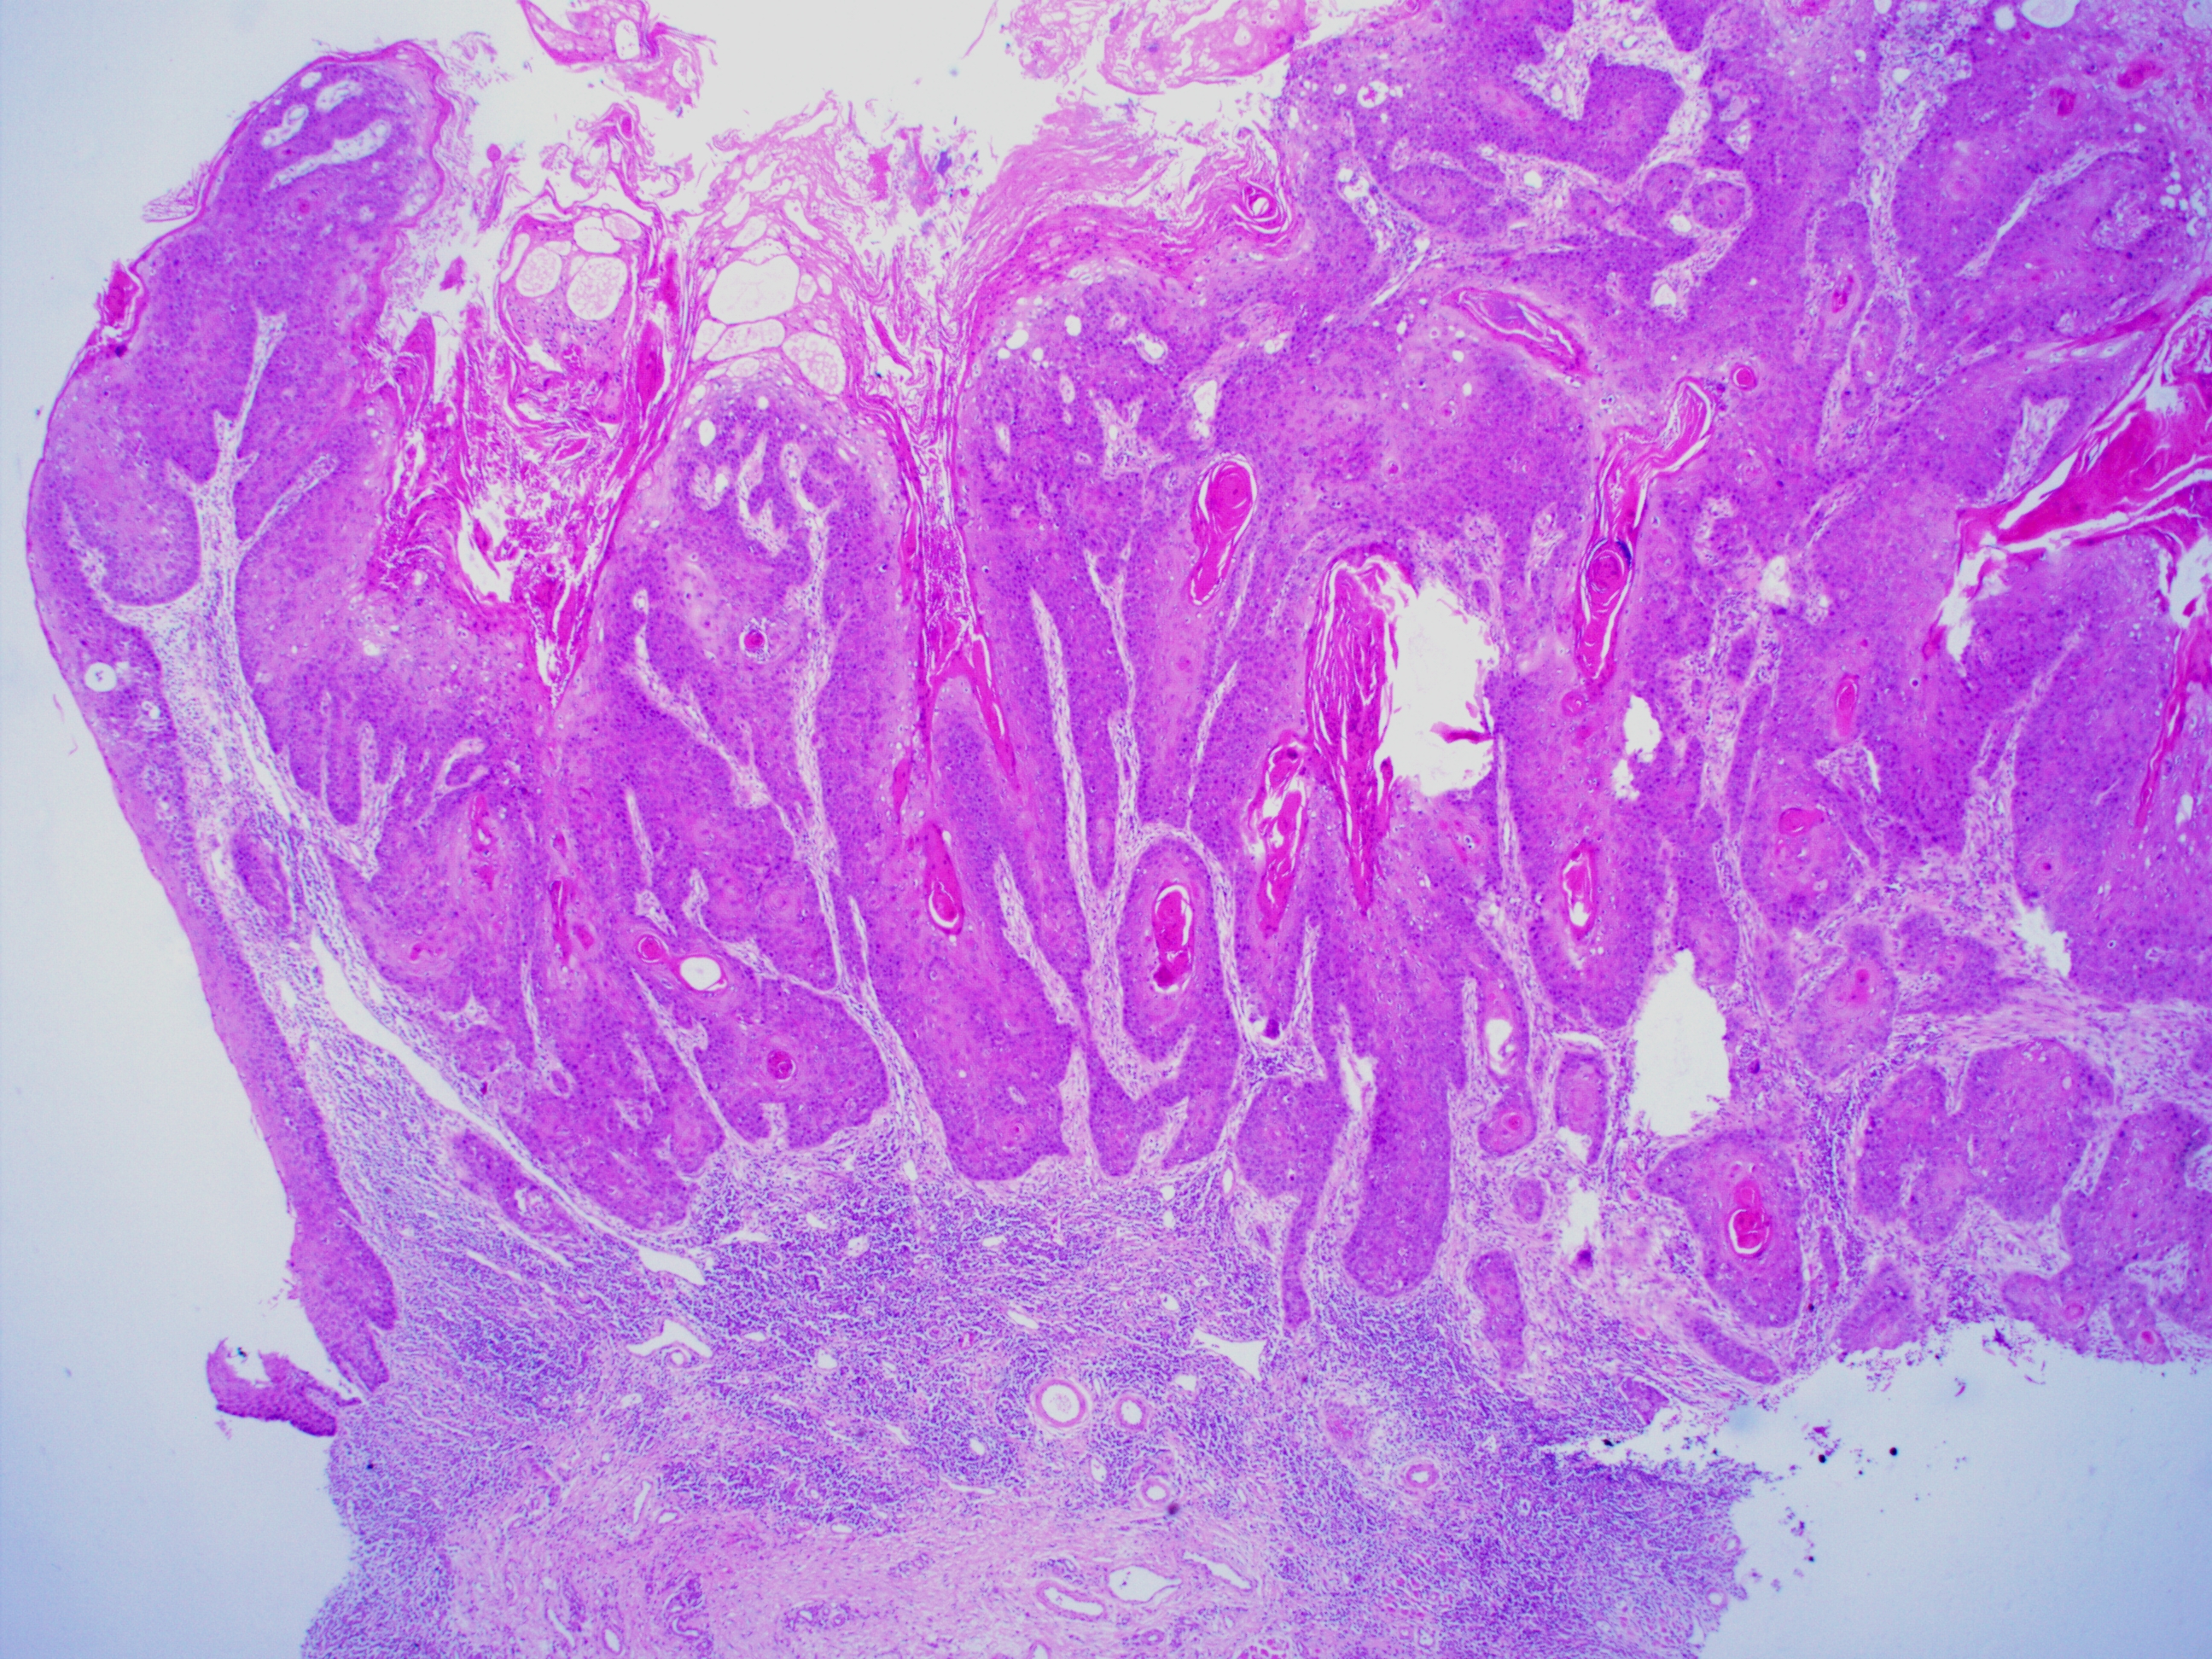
(H&E, 2x objective)
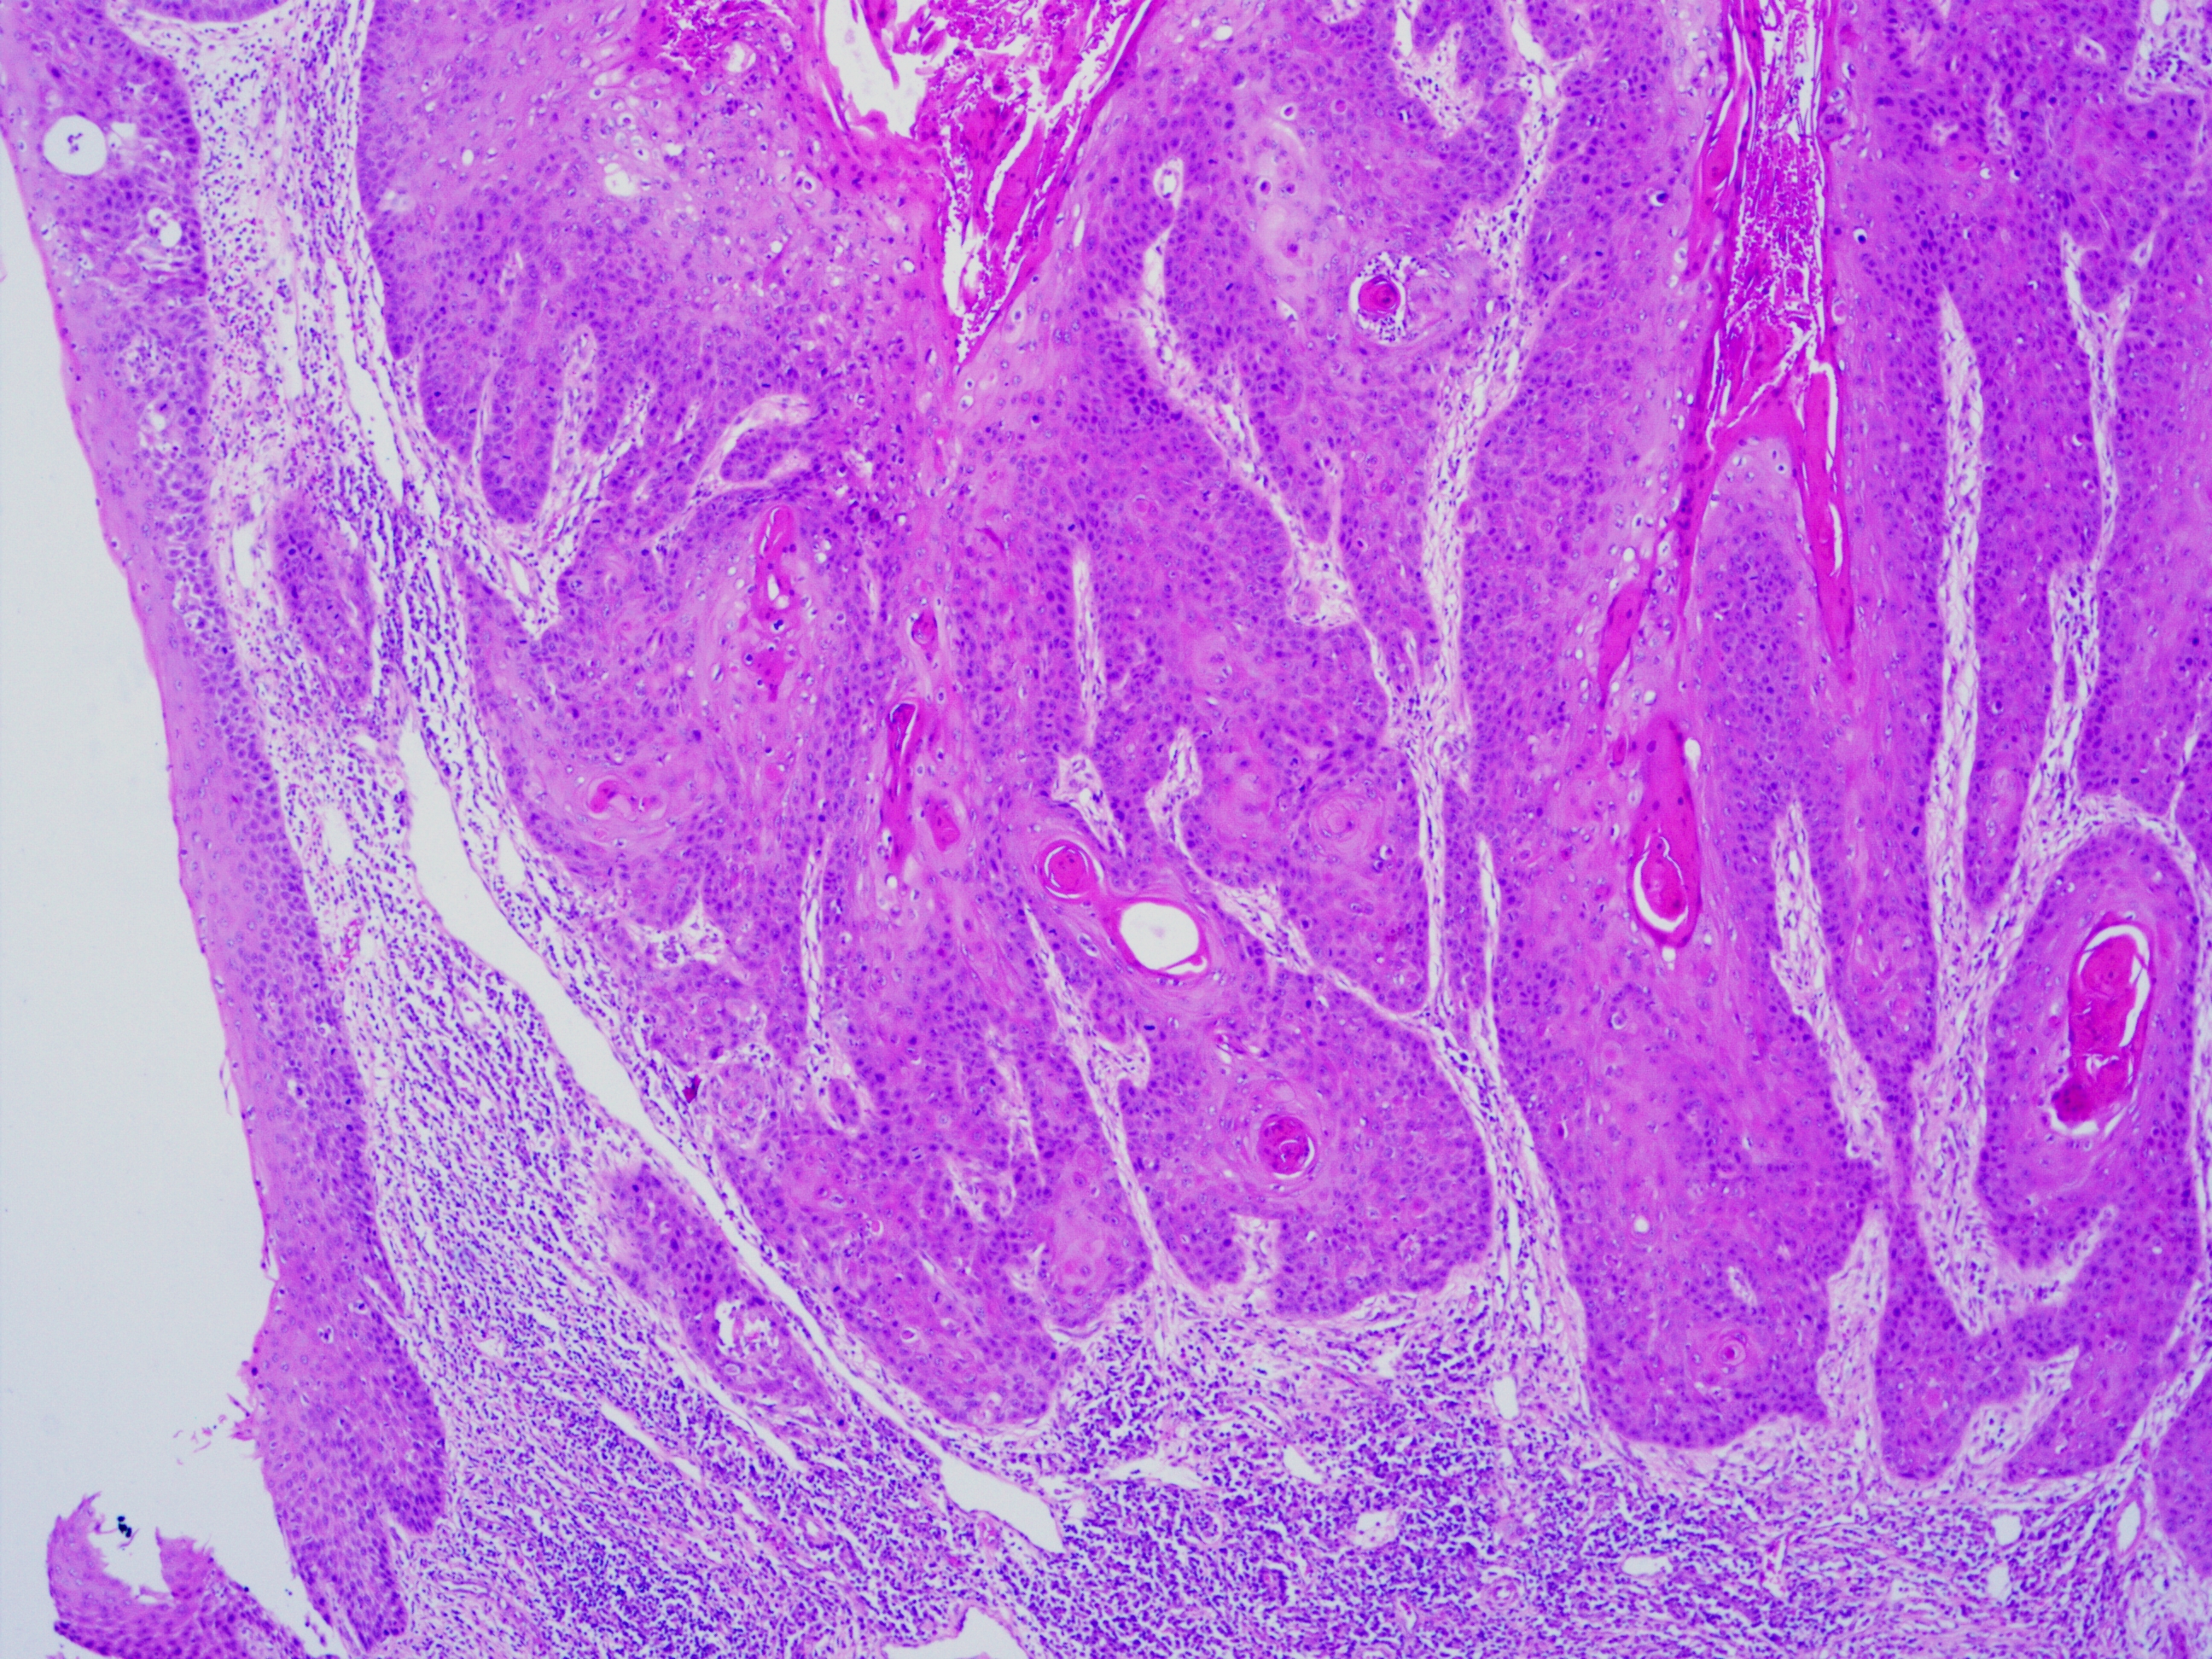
(H&E, 4x objective)
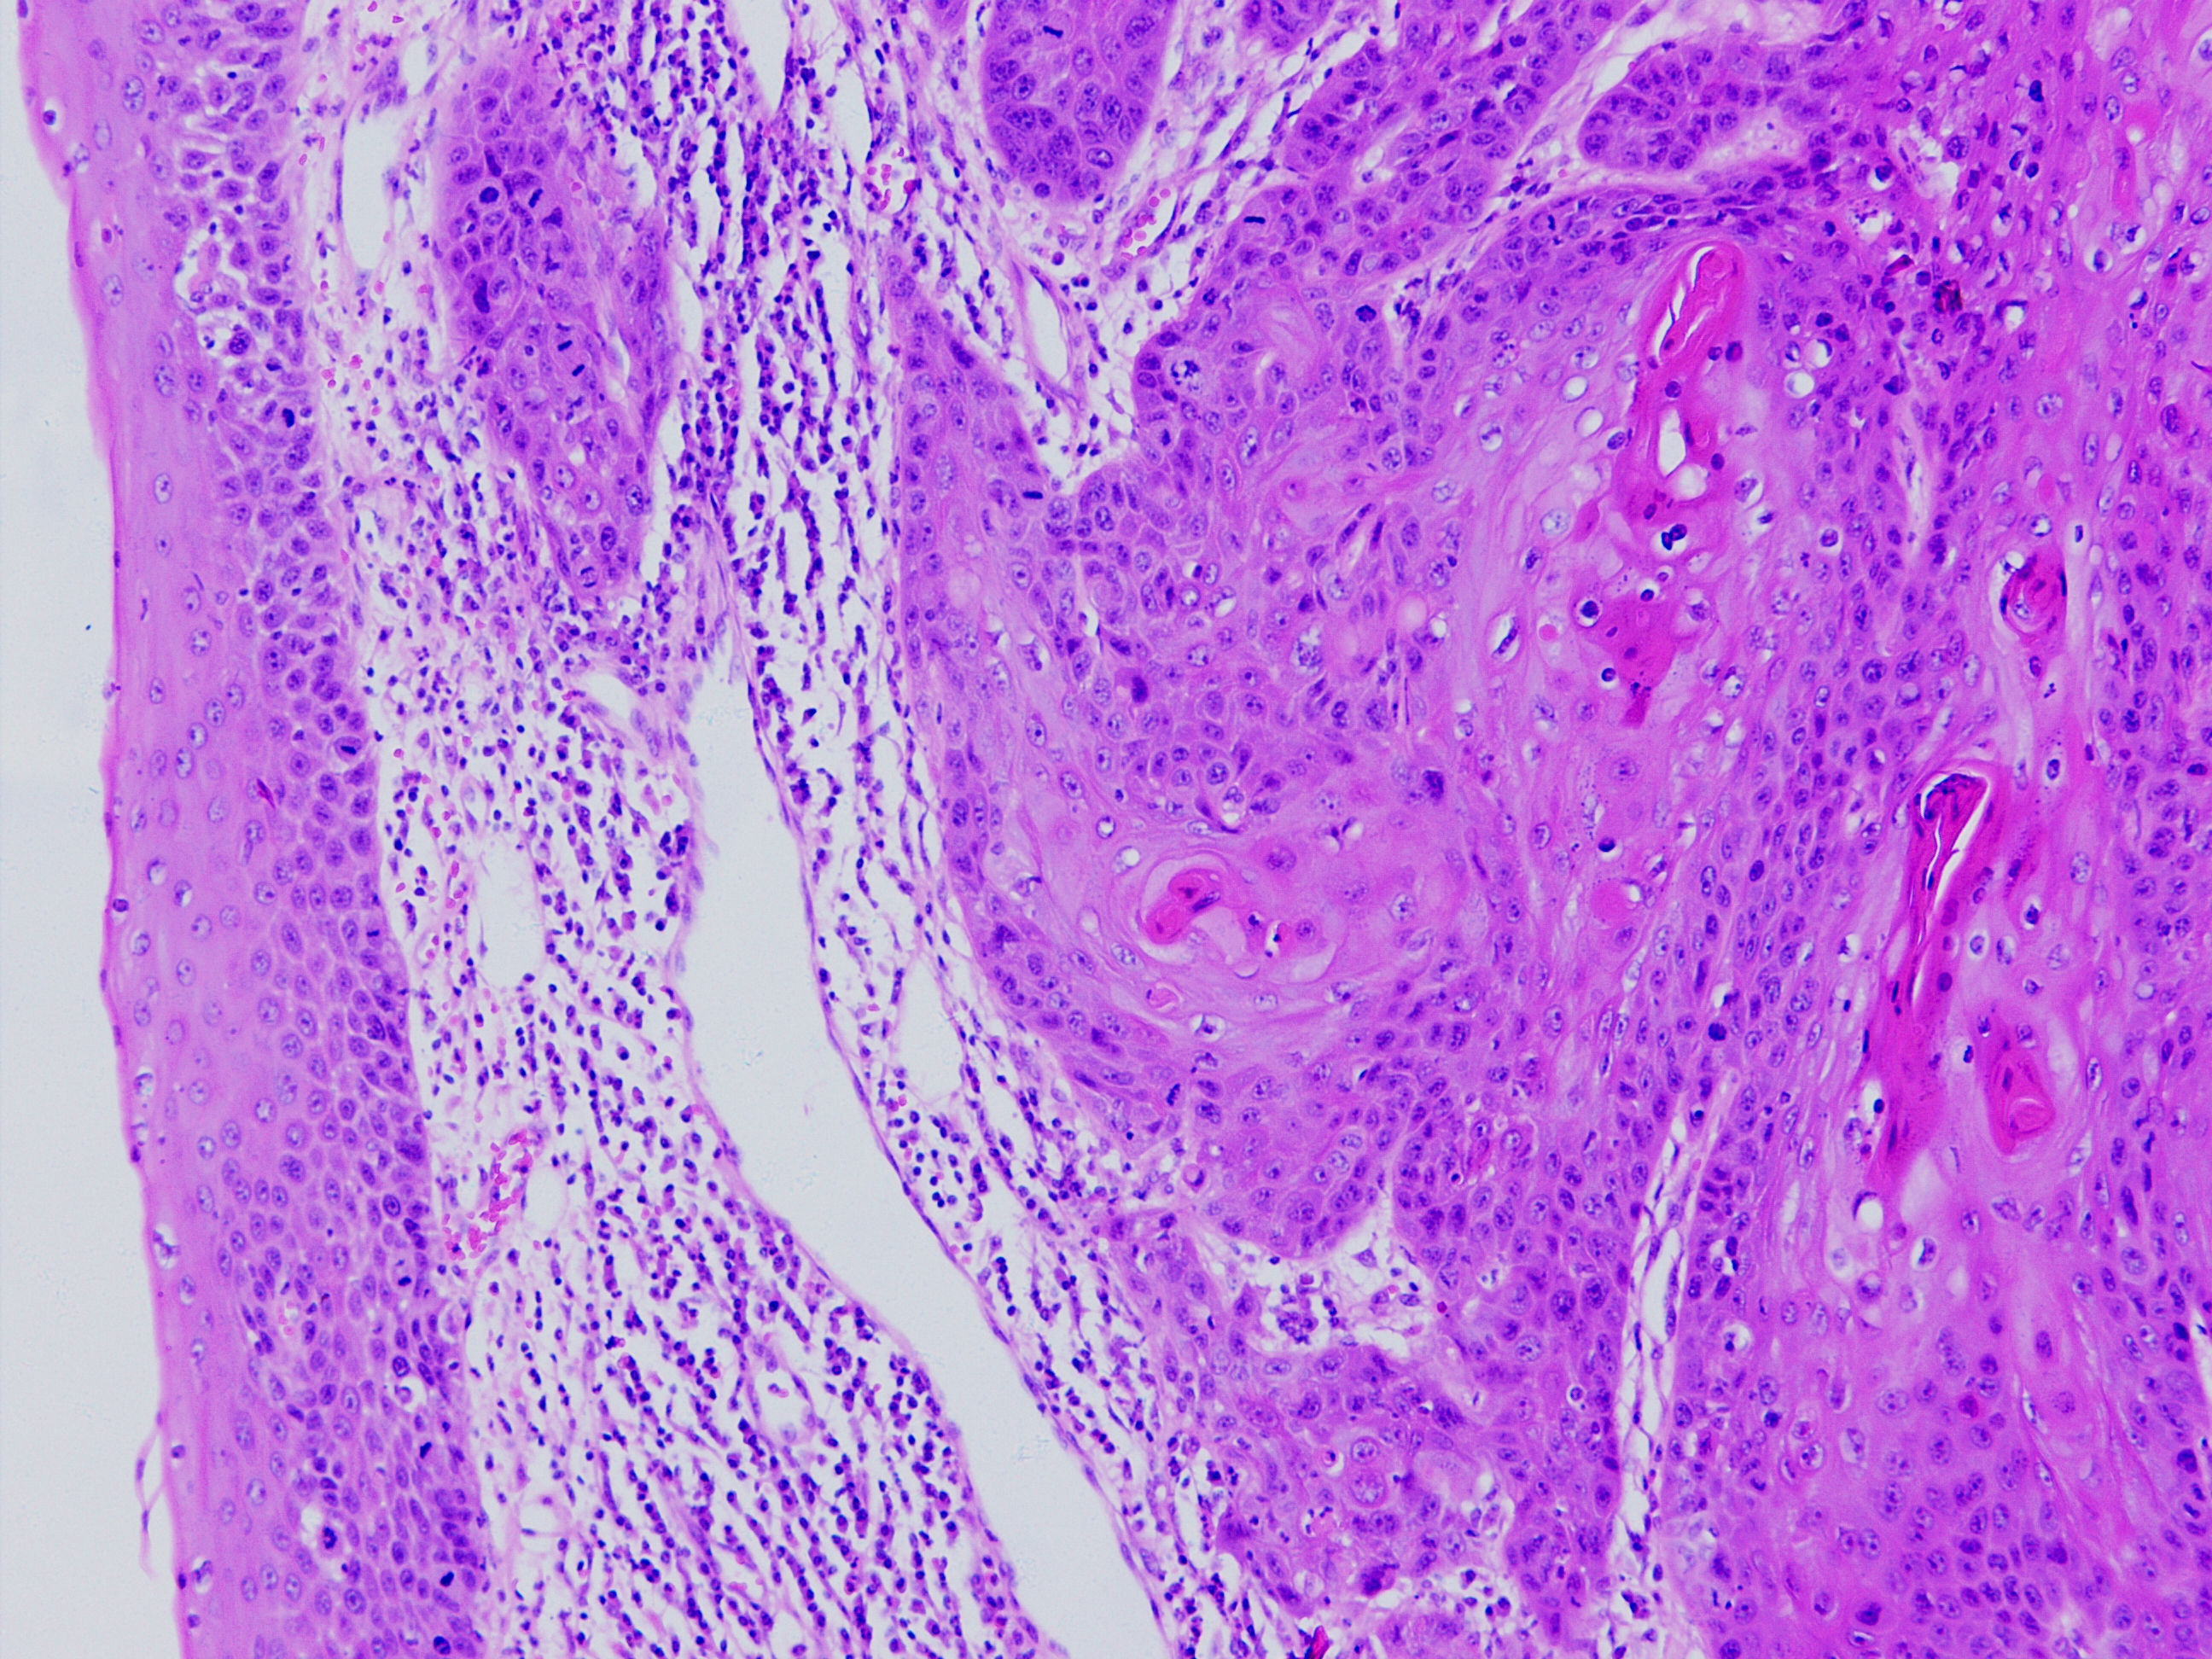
(H&E, 10x objective)
Light microscopy, hematoxylin and eosin stain, tissue from the tongue. In view is the lesion.
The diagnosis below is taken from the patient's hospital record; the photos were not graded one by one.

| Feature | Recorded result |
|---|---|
| Diagnosis | squamous cell carcinoma |
| Histologic grade | well differentiated |